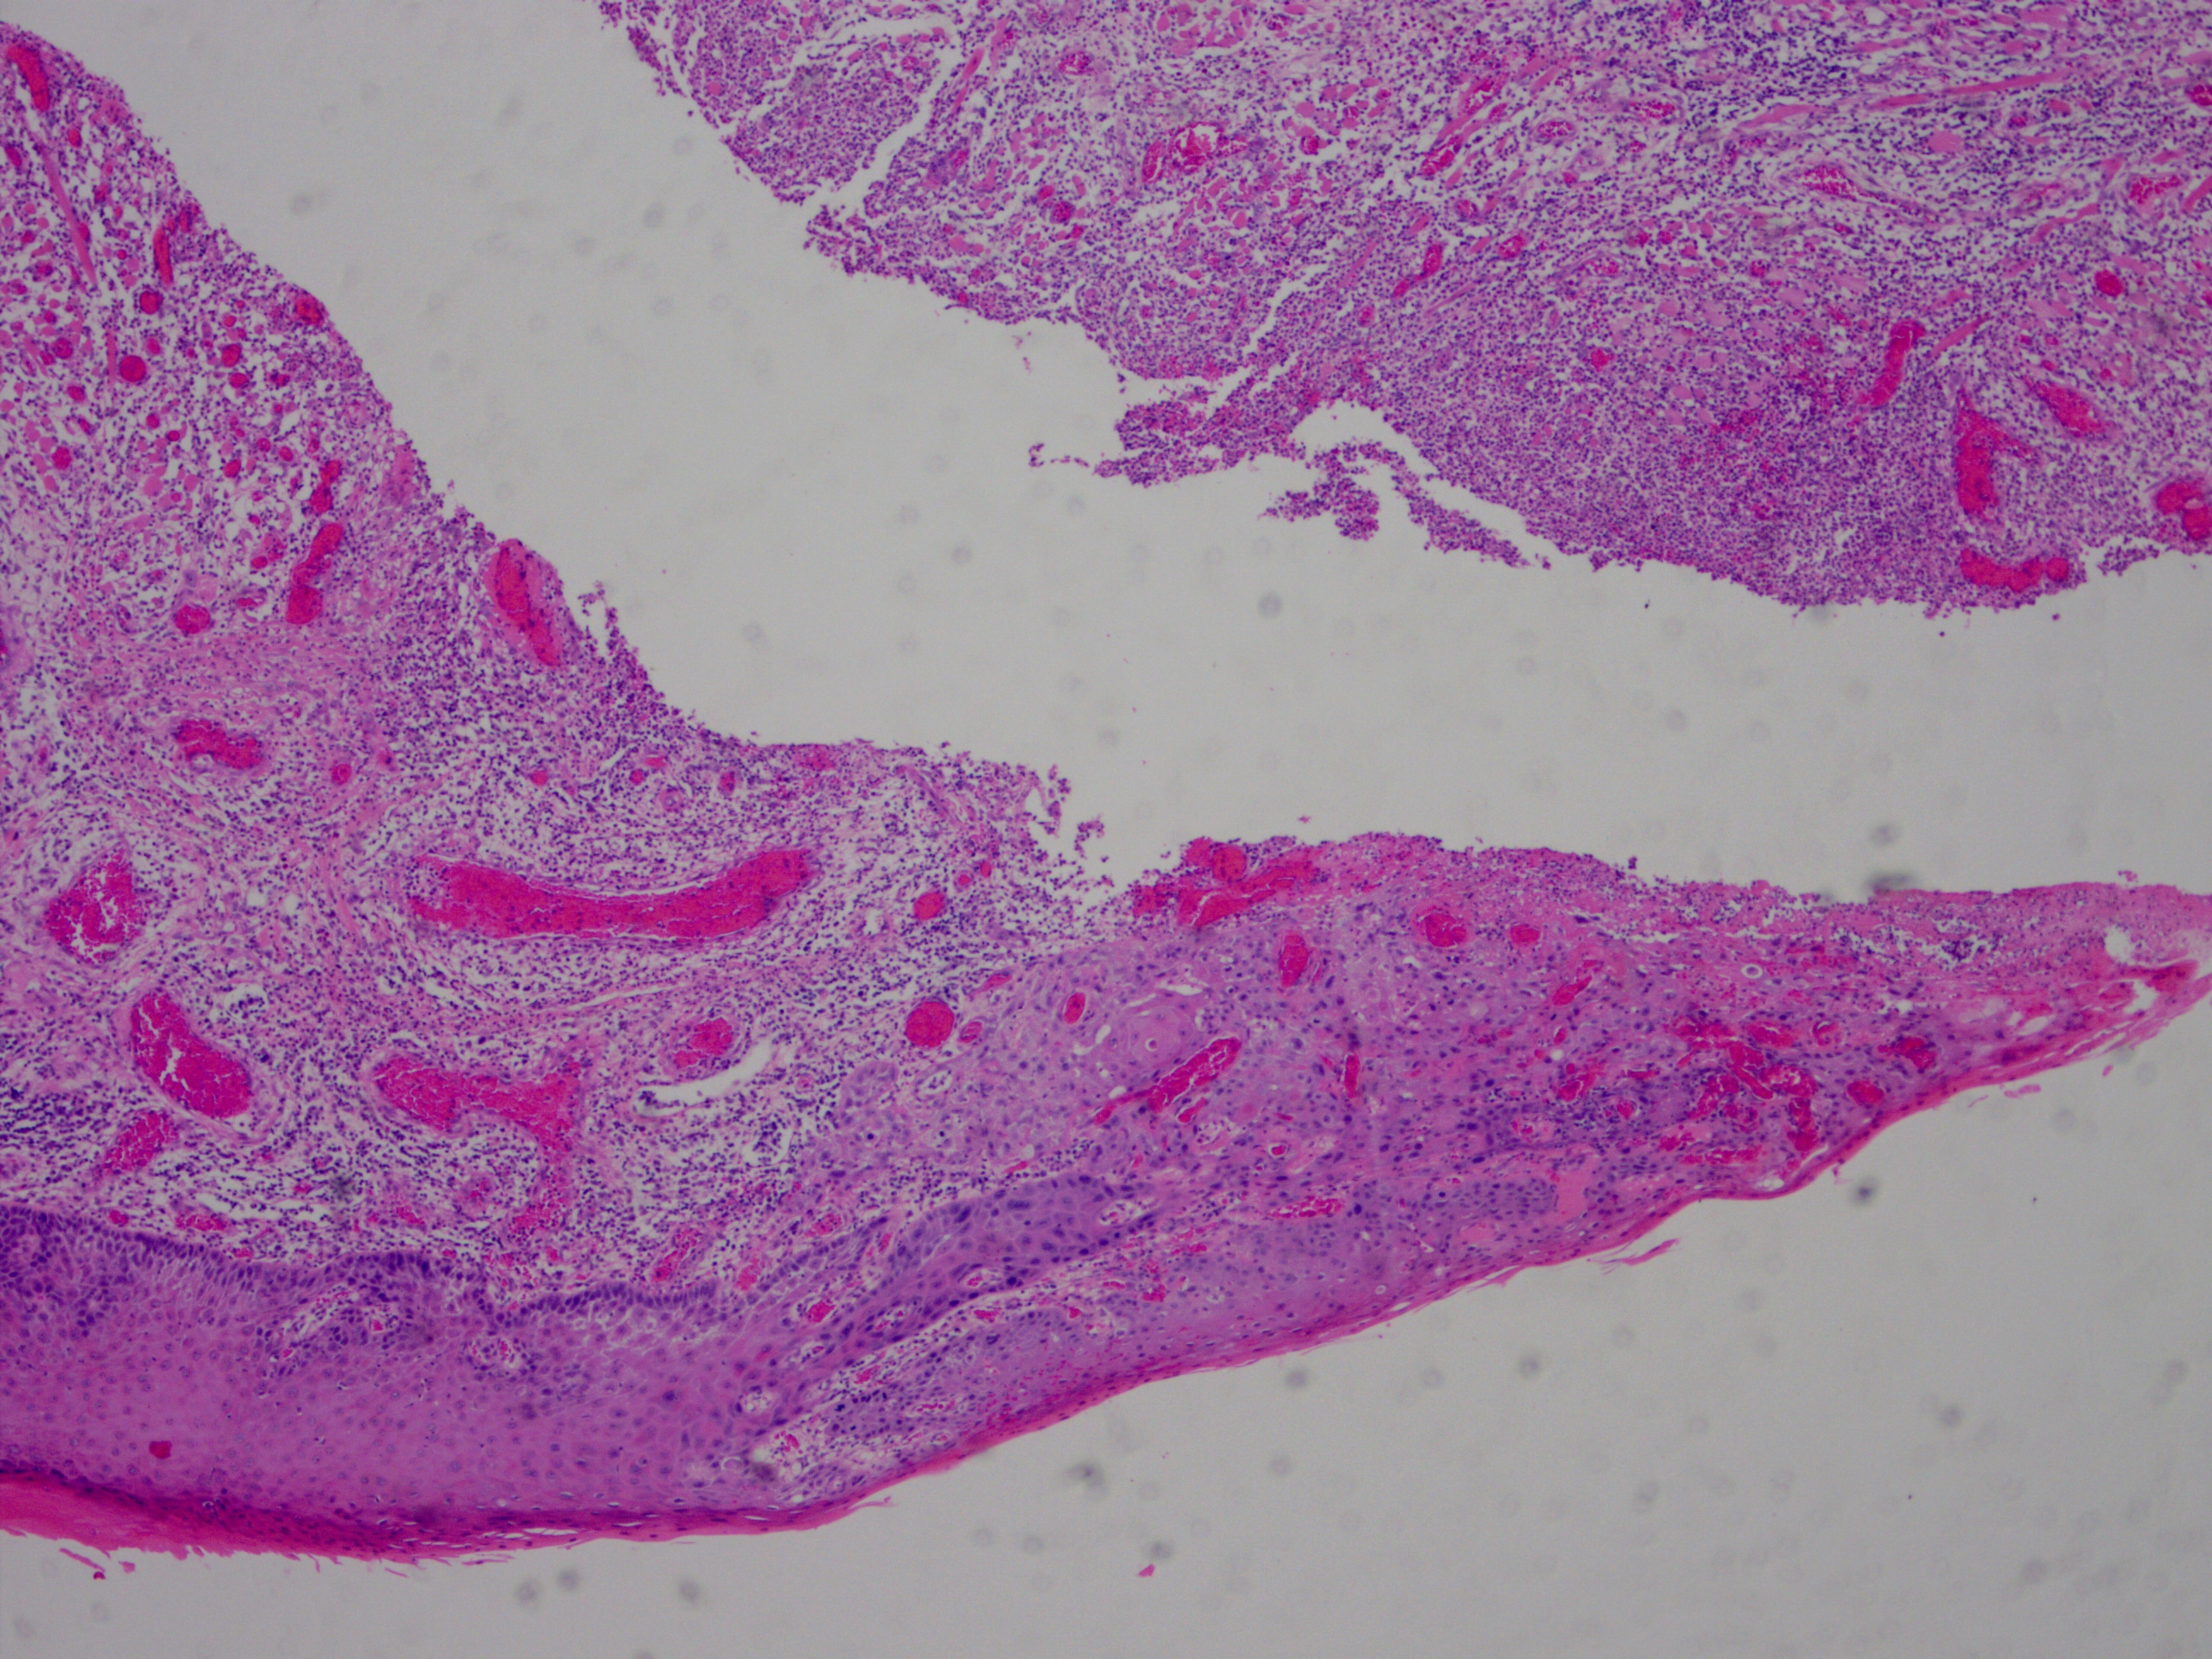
Image 1: H&E stain, original magnification ×40.
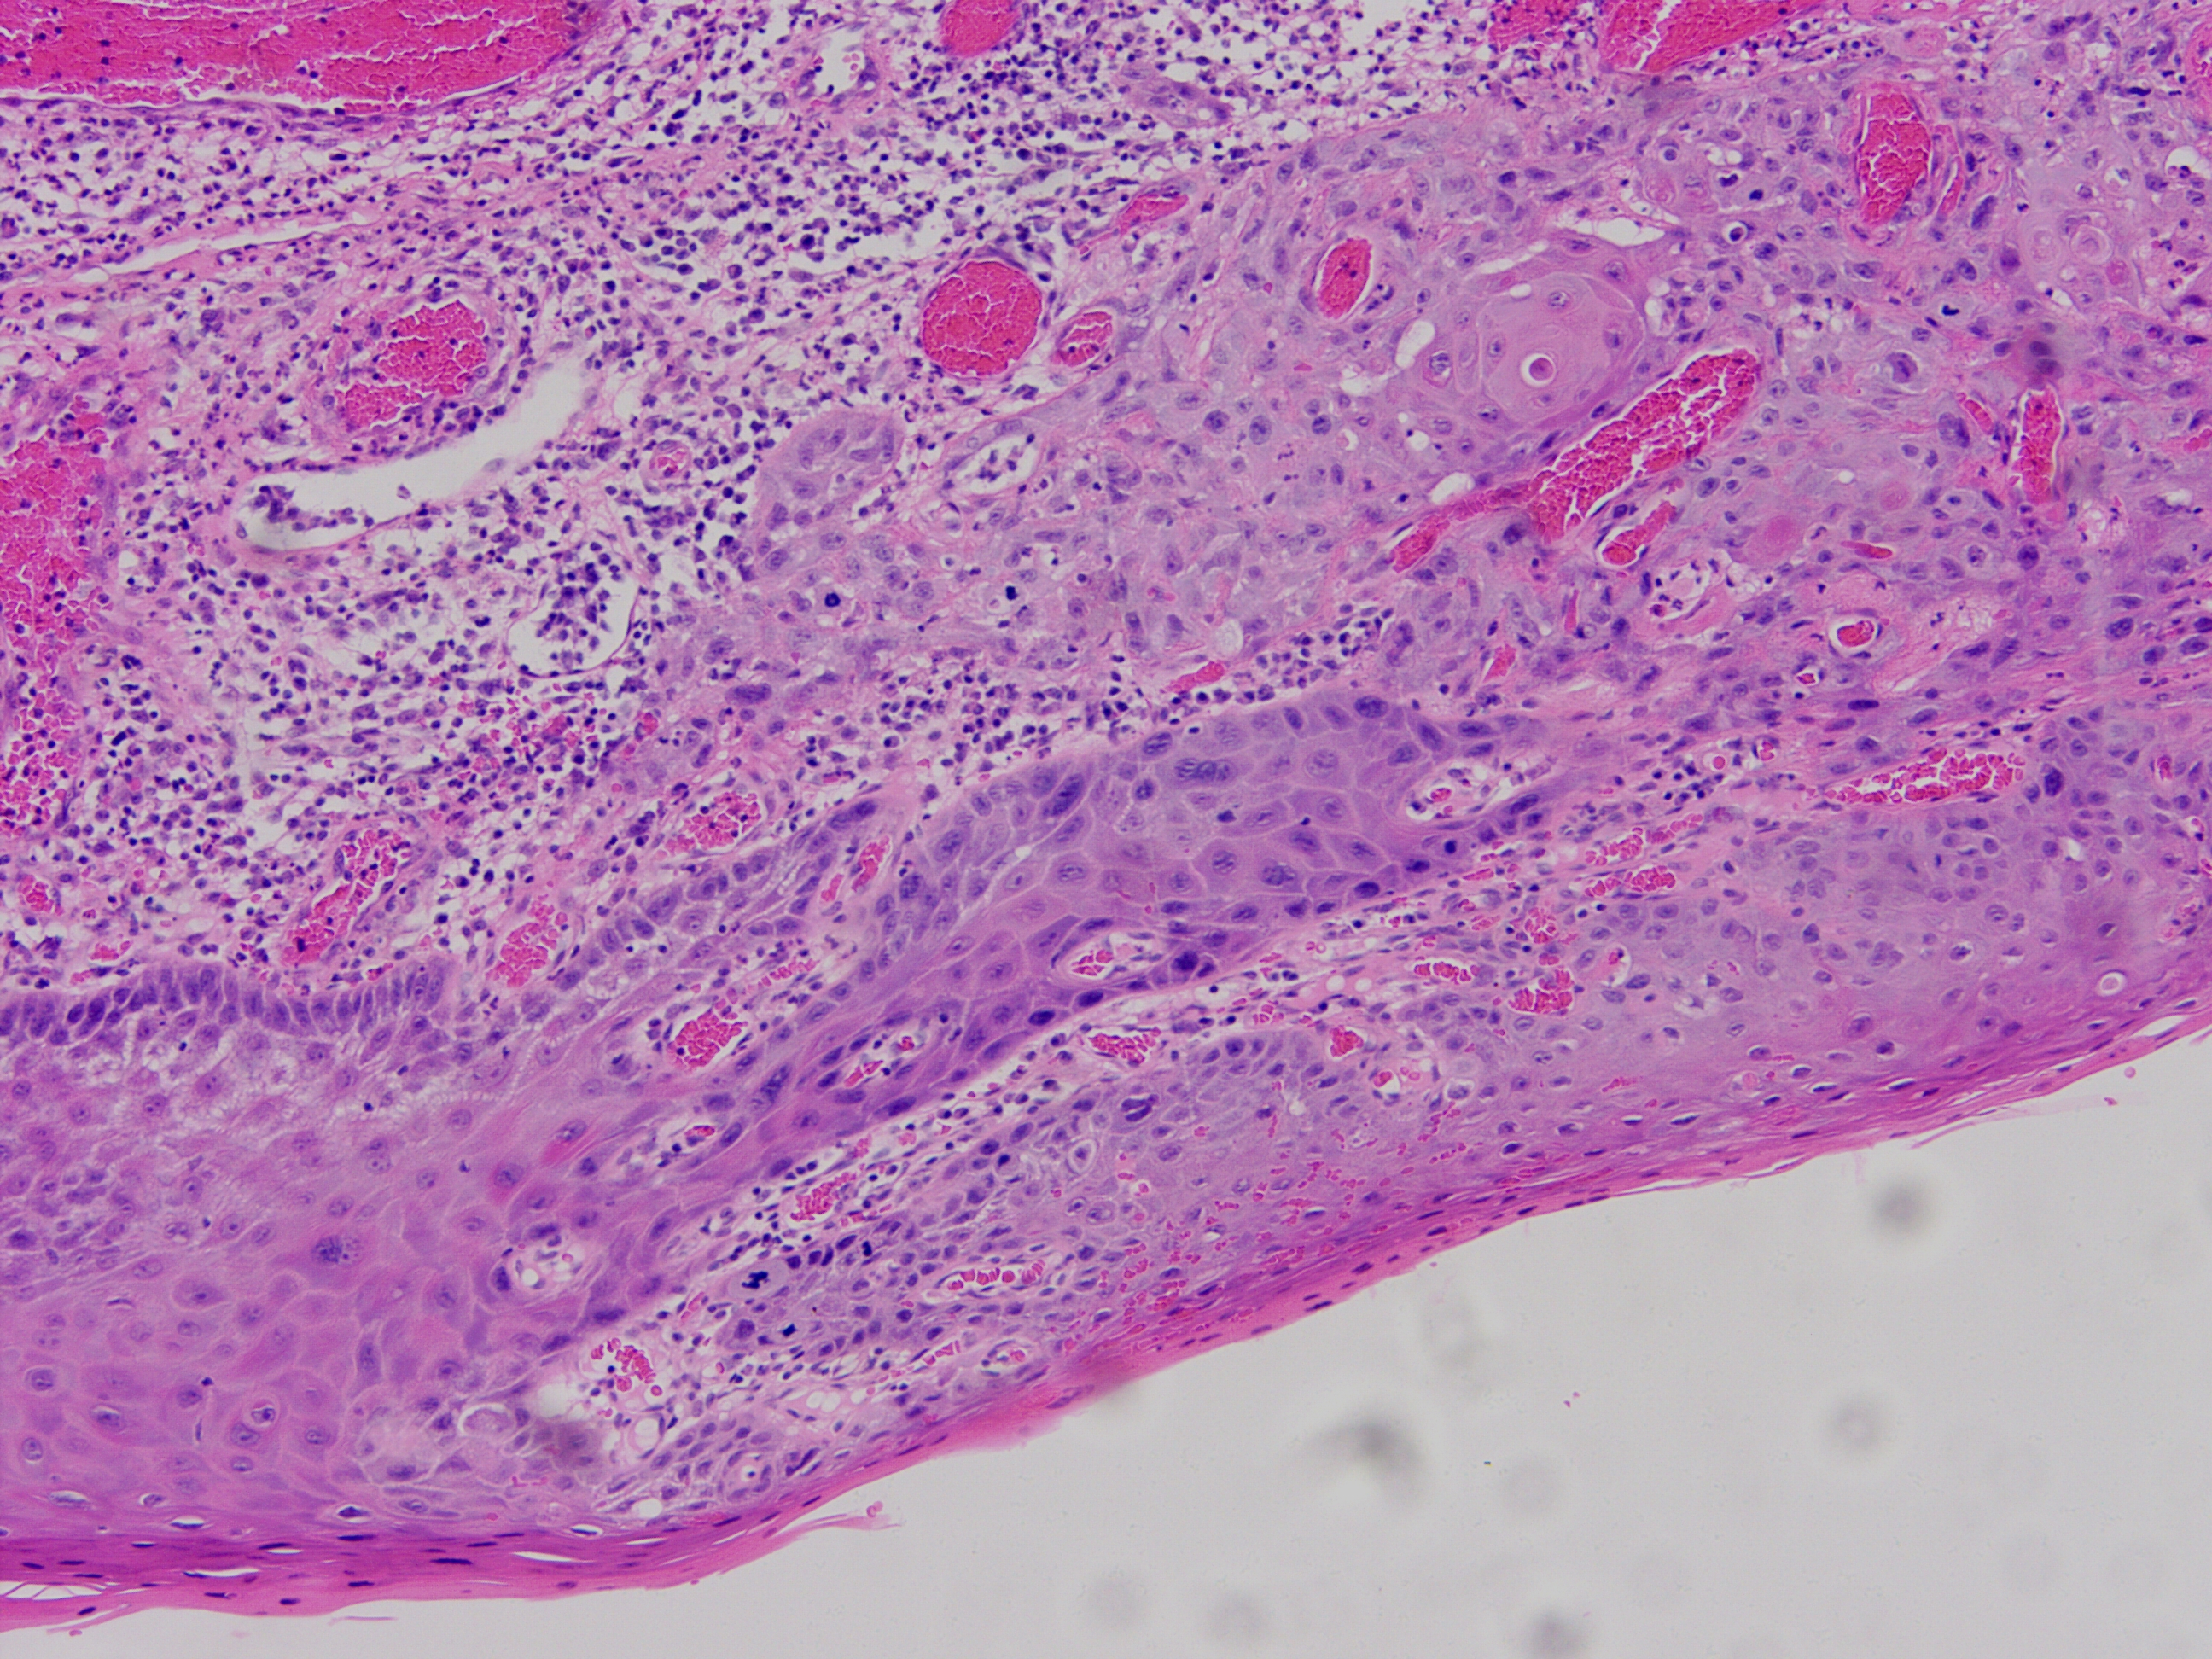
Image 2: H&E stain, original magnification ×100.
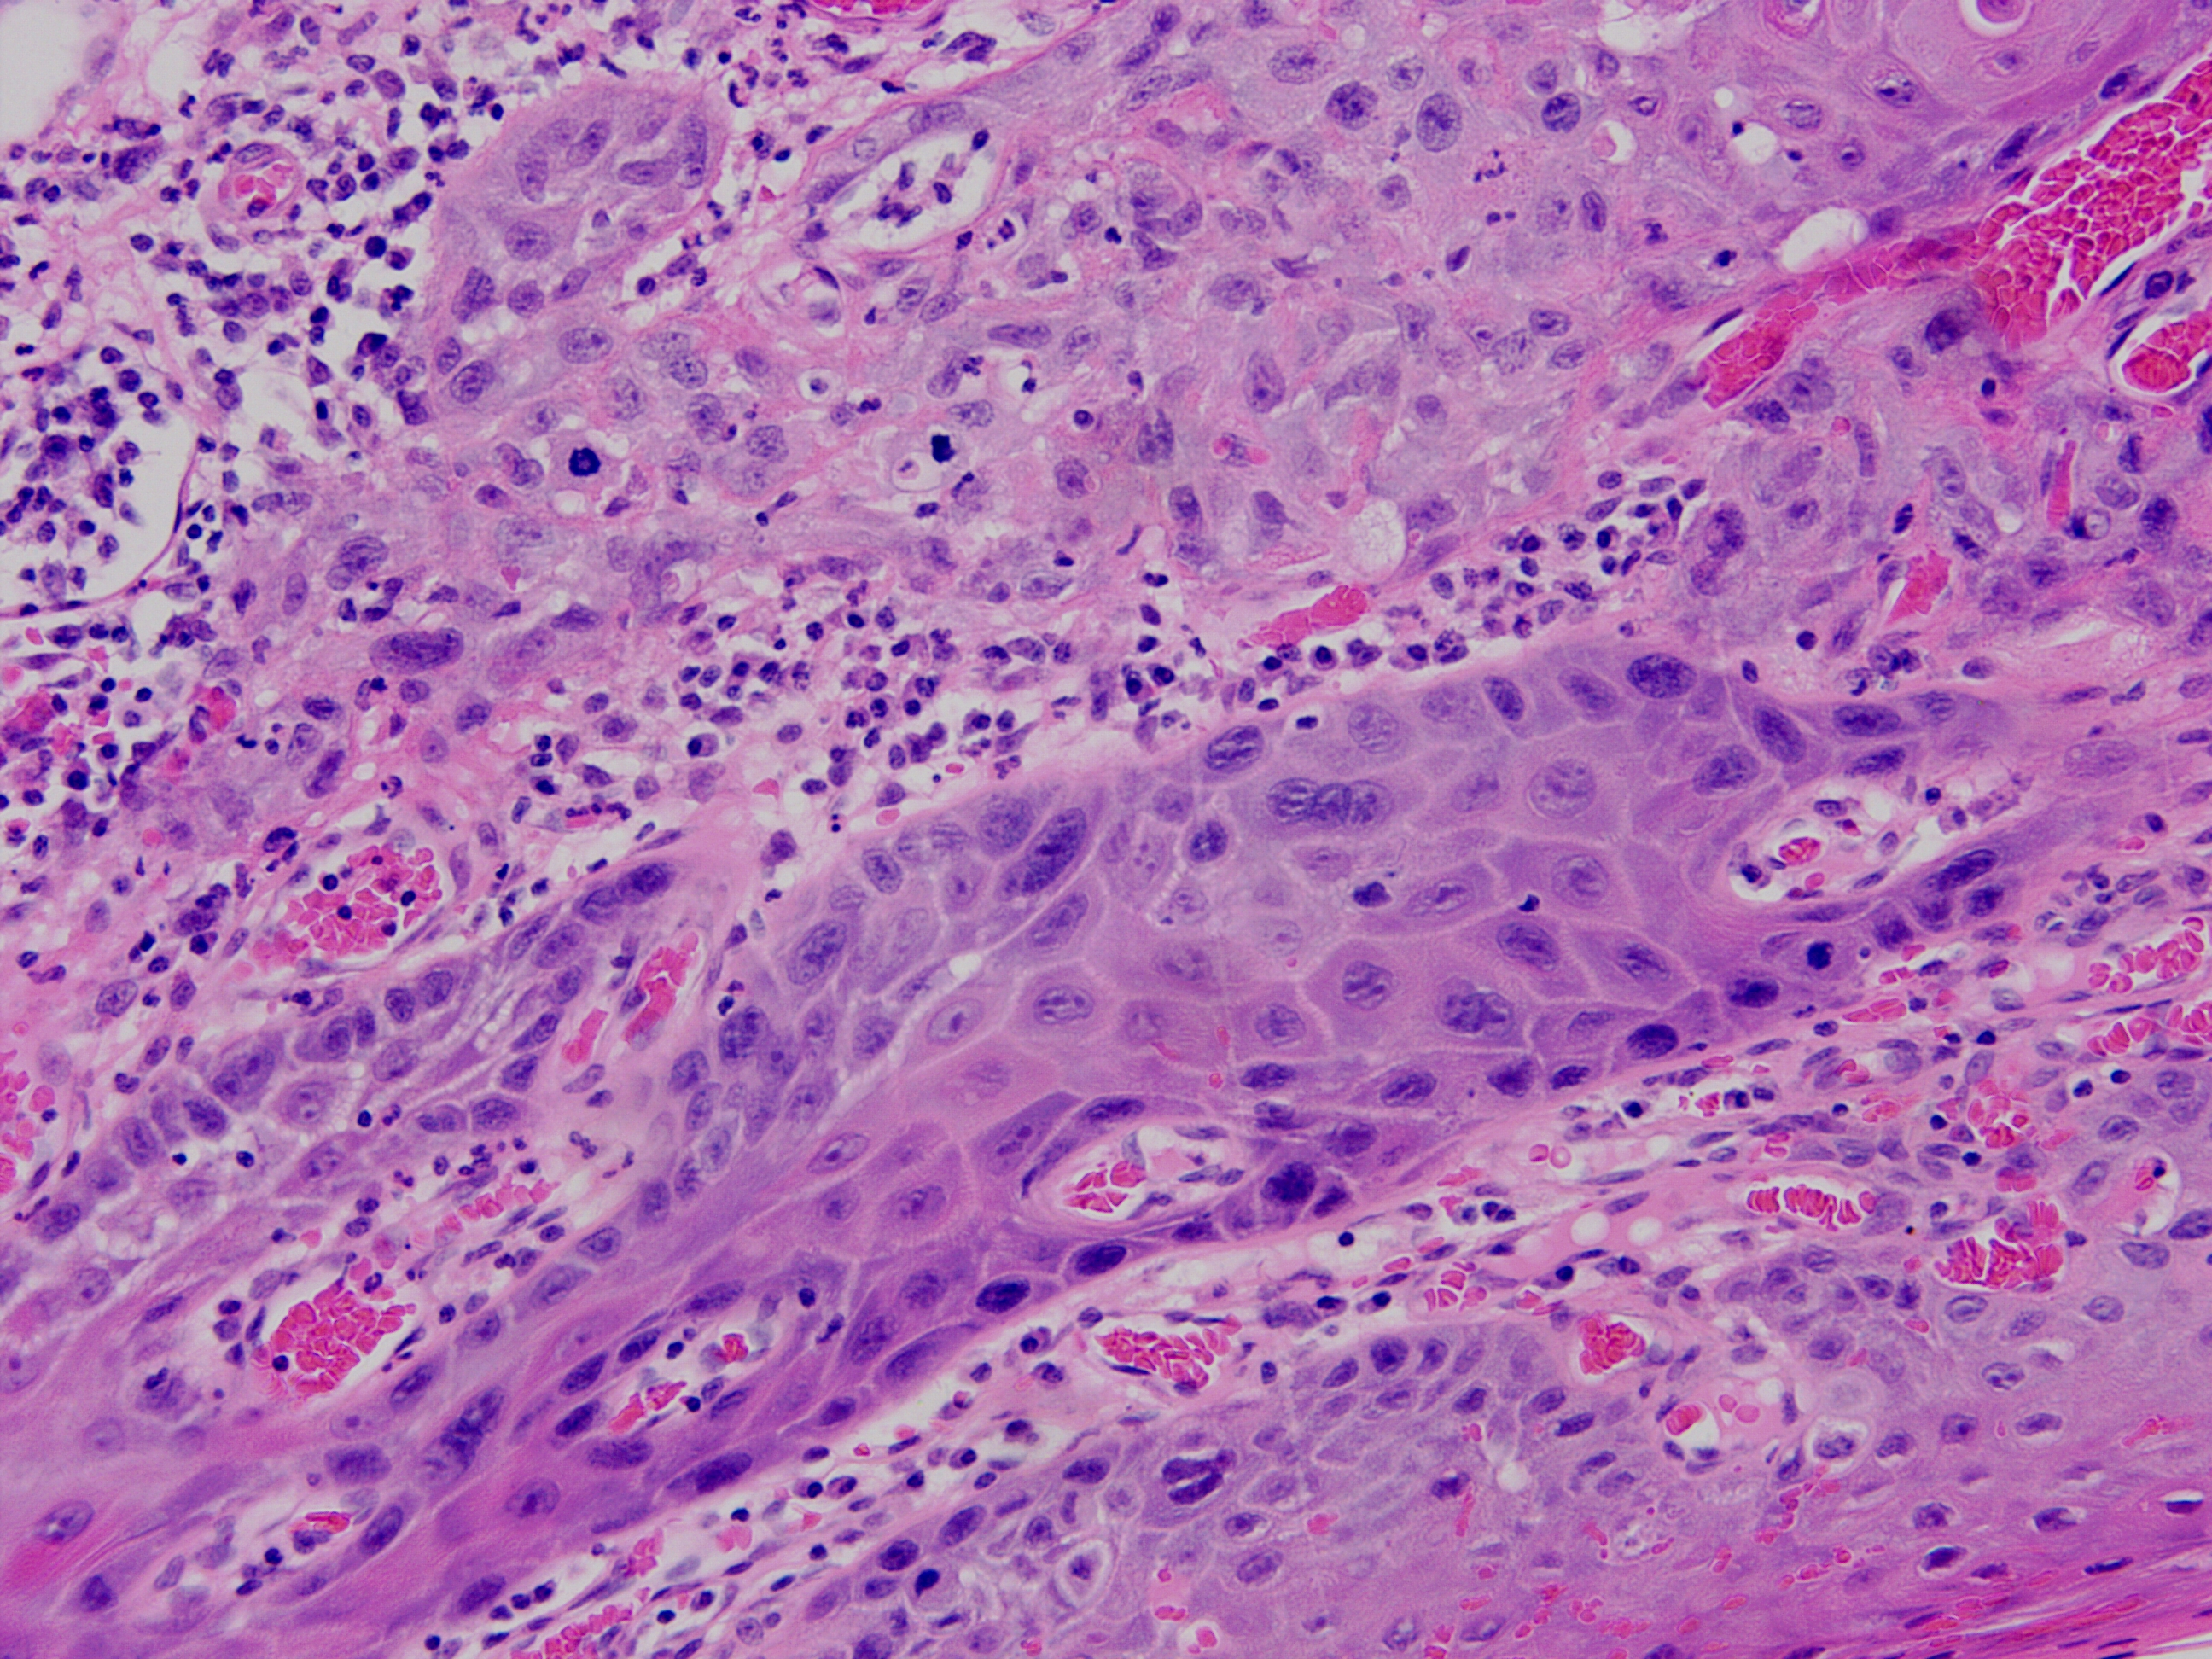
Image 3: H&E stain, original magnification ×200.
Hematoxylin and eosin section from the tongue, with the lesion photographed through the microscope.
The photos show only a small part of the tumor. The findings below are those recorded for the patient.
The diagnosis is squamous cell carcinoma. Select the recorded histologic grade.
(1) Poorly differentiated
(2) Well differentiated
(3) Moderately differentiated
Answer: (2) Well differentiated.
The record shows no perineural invasion (PNI), vascular invasion or metastasis to head and neck lymph nodes. The resection margin was clear of tumor.